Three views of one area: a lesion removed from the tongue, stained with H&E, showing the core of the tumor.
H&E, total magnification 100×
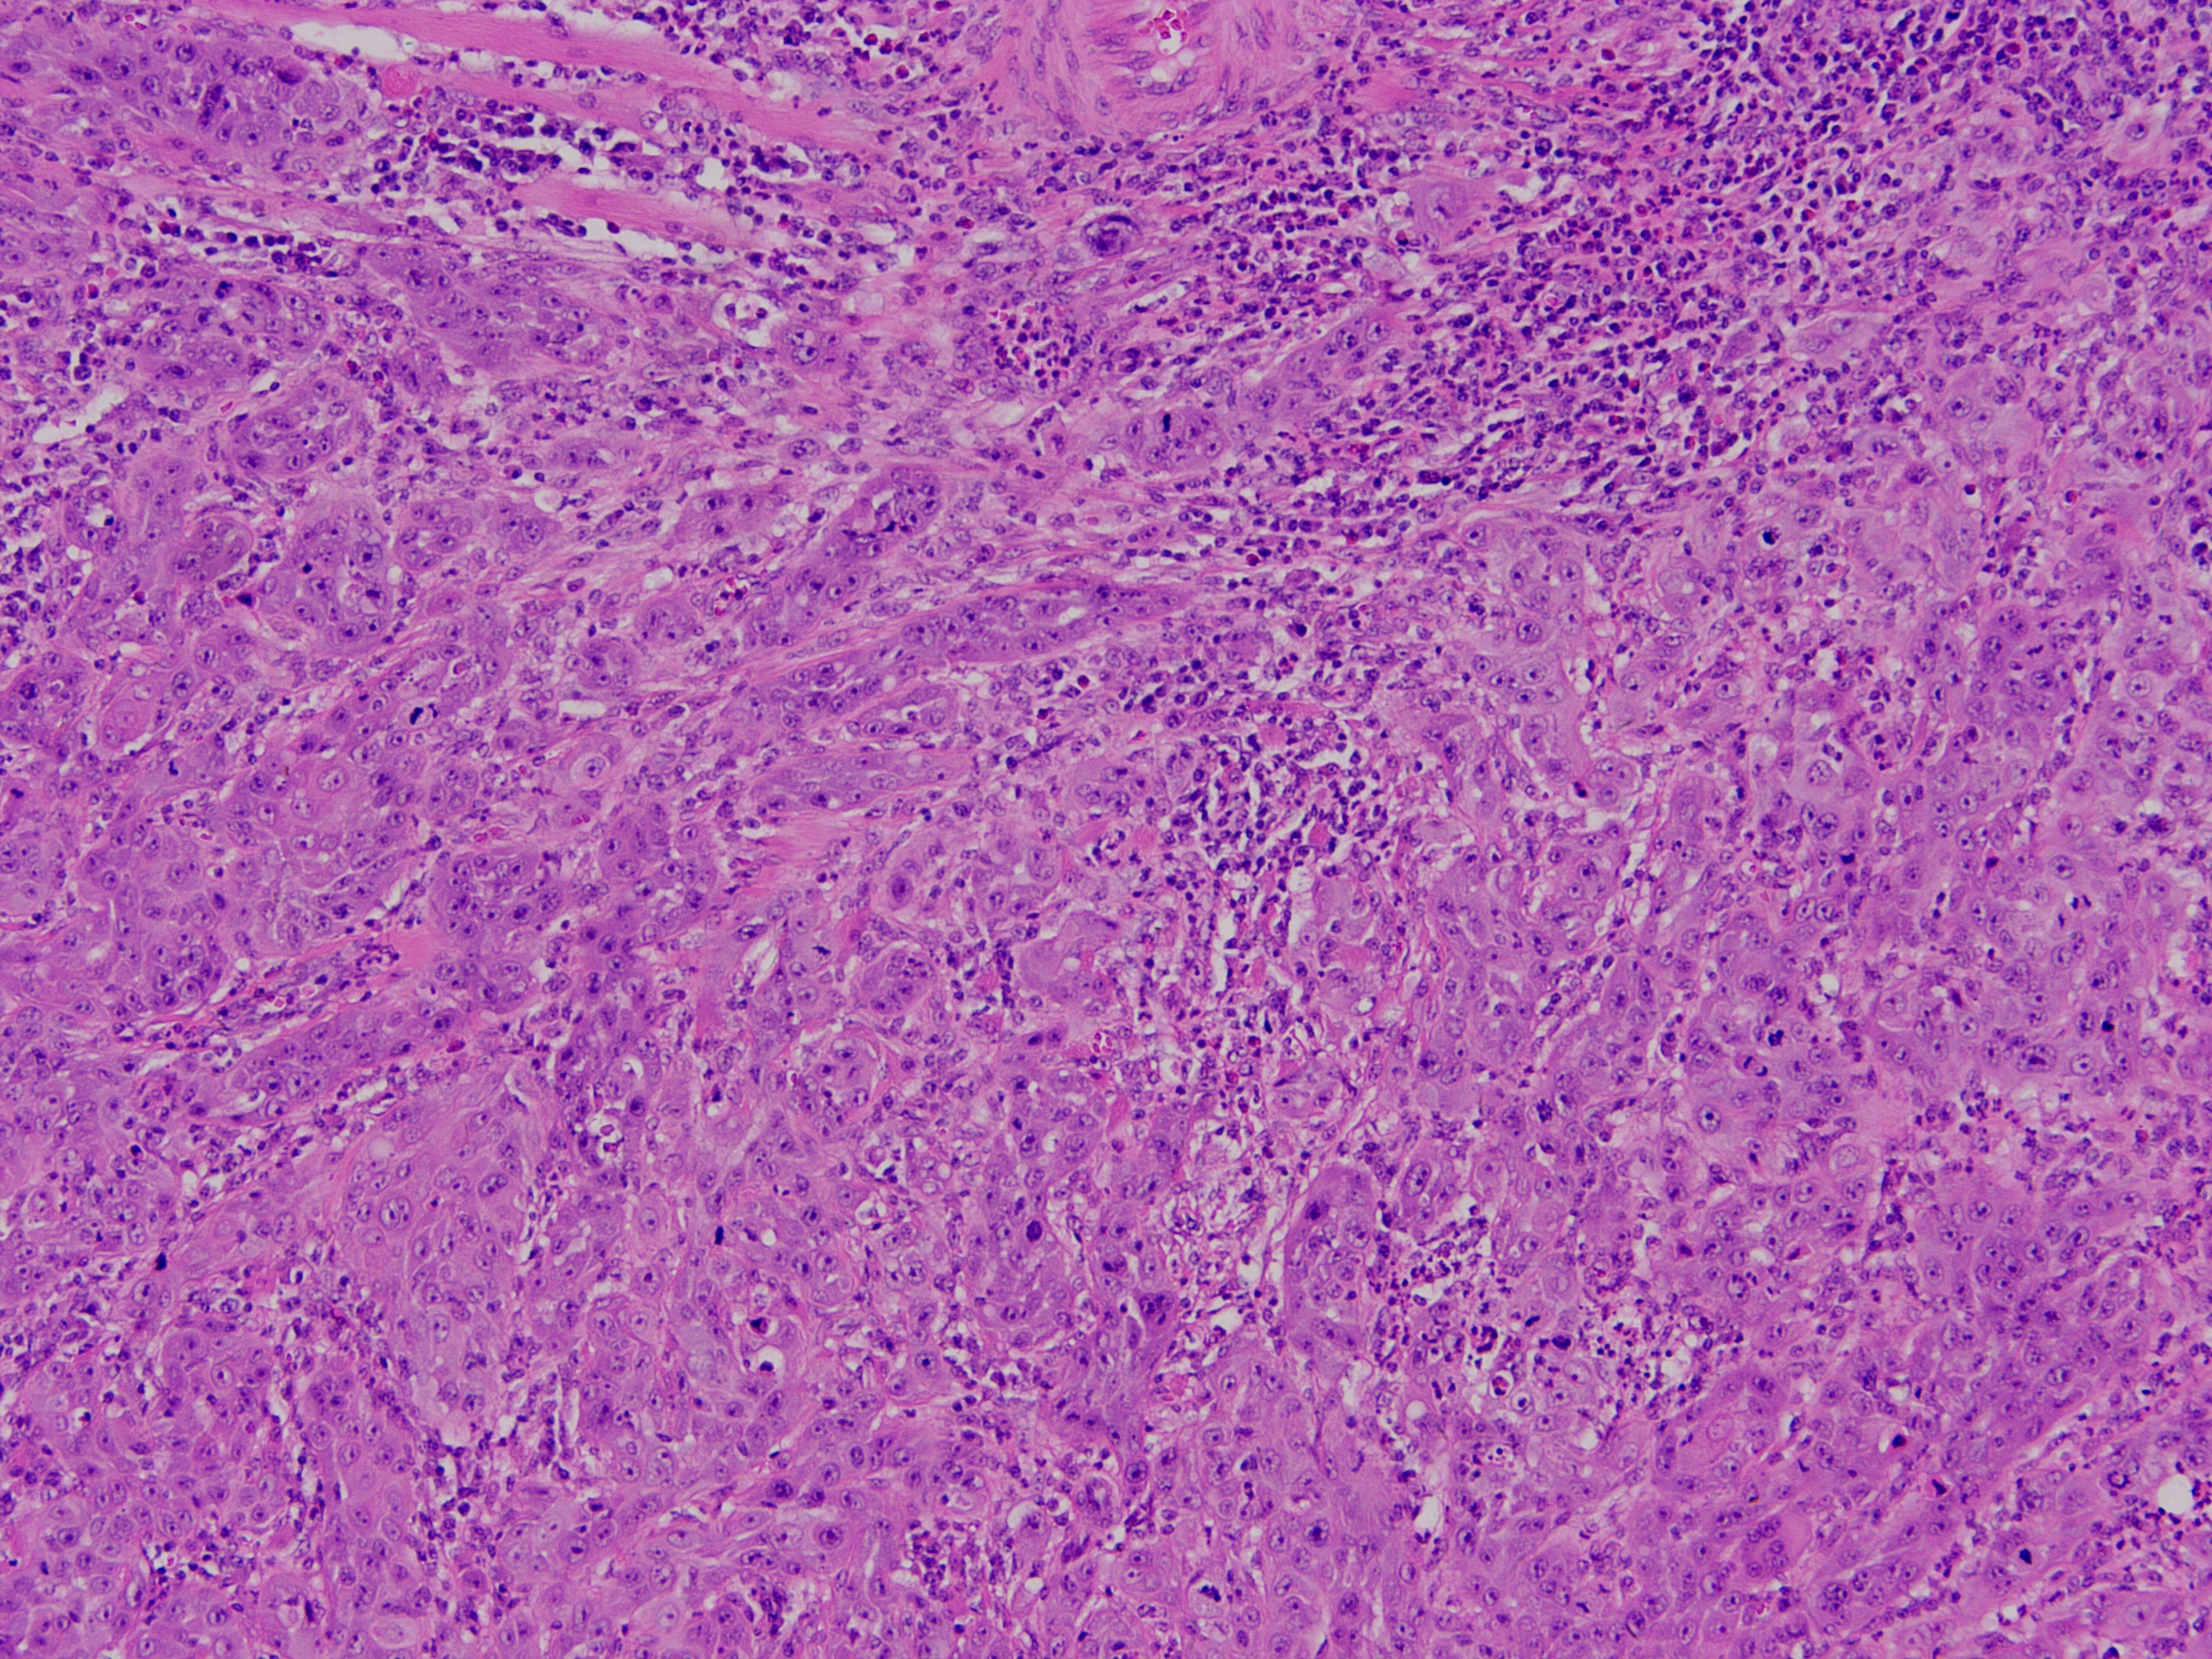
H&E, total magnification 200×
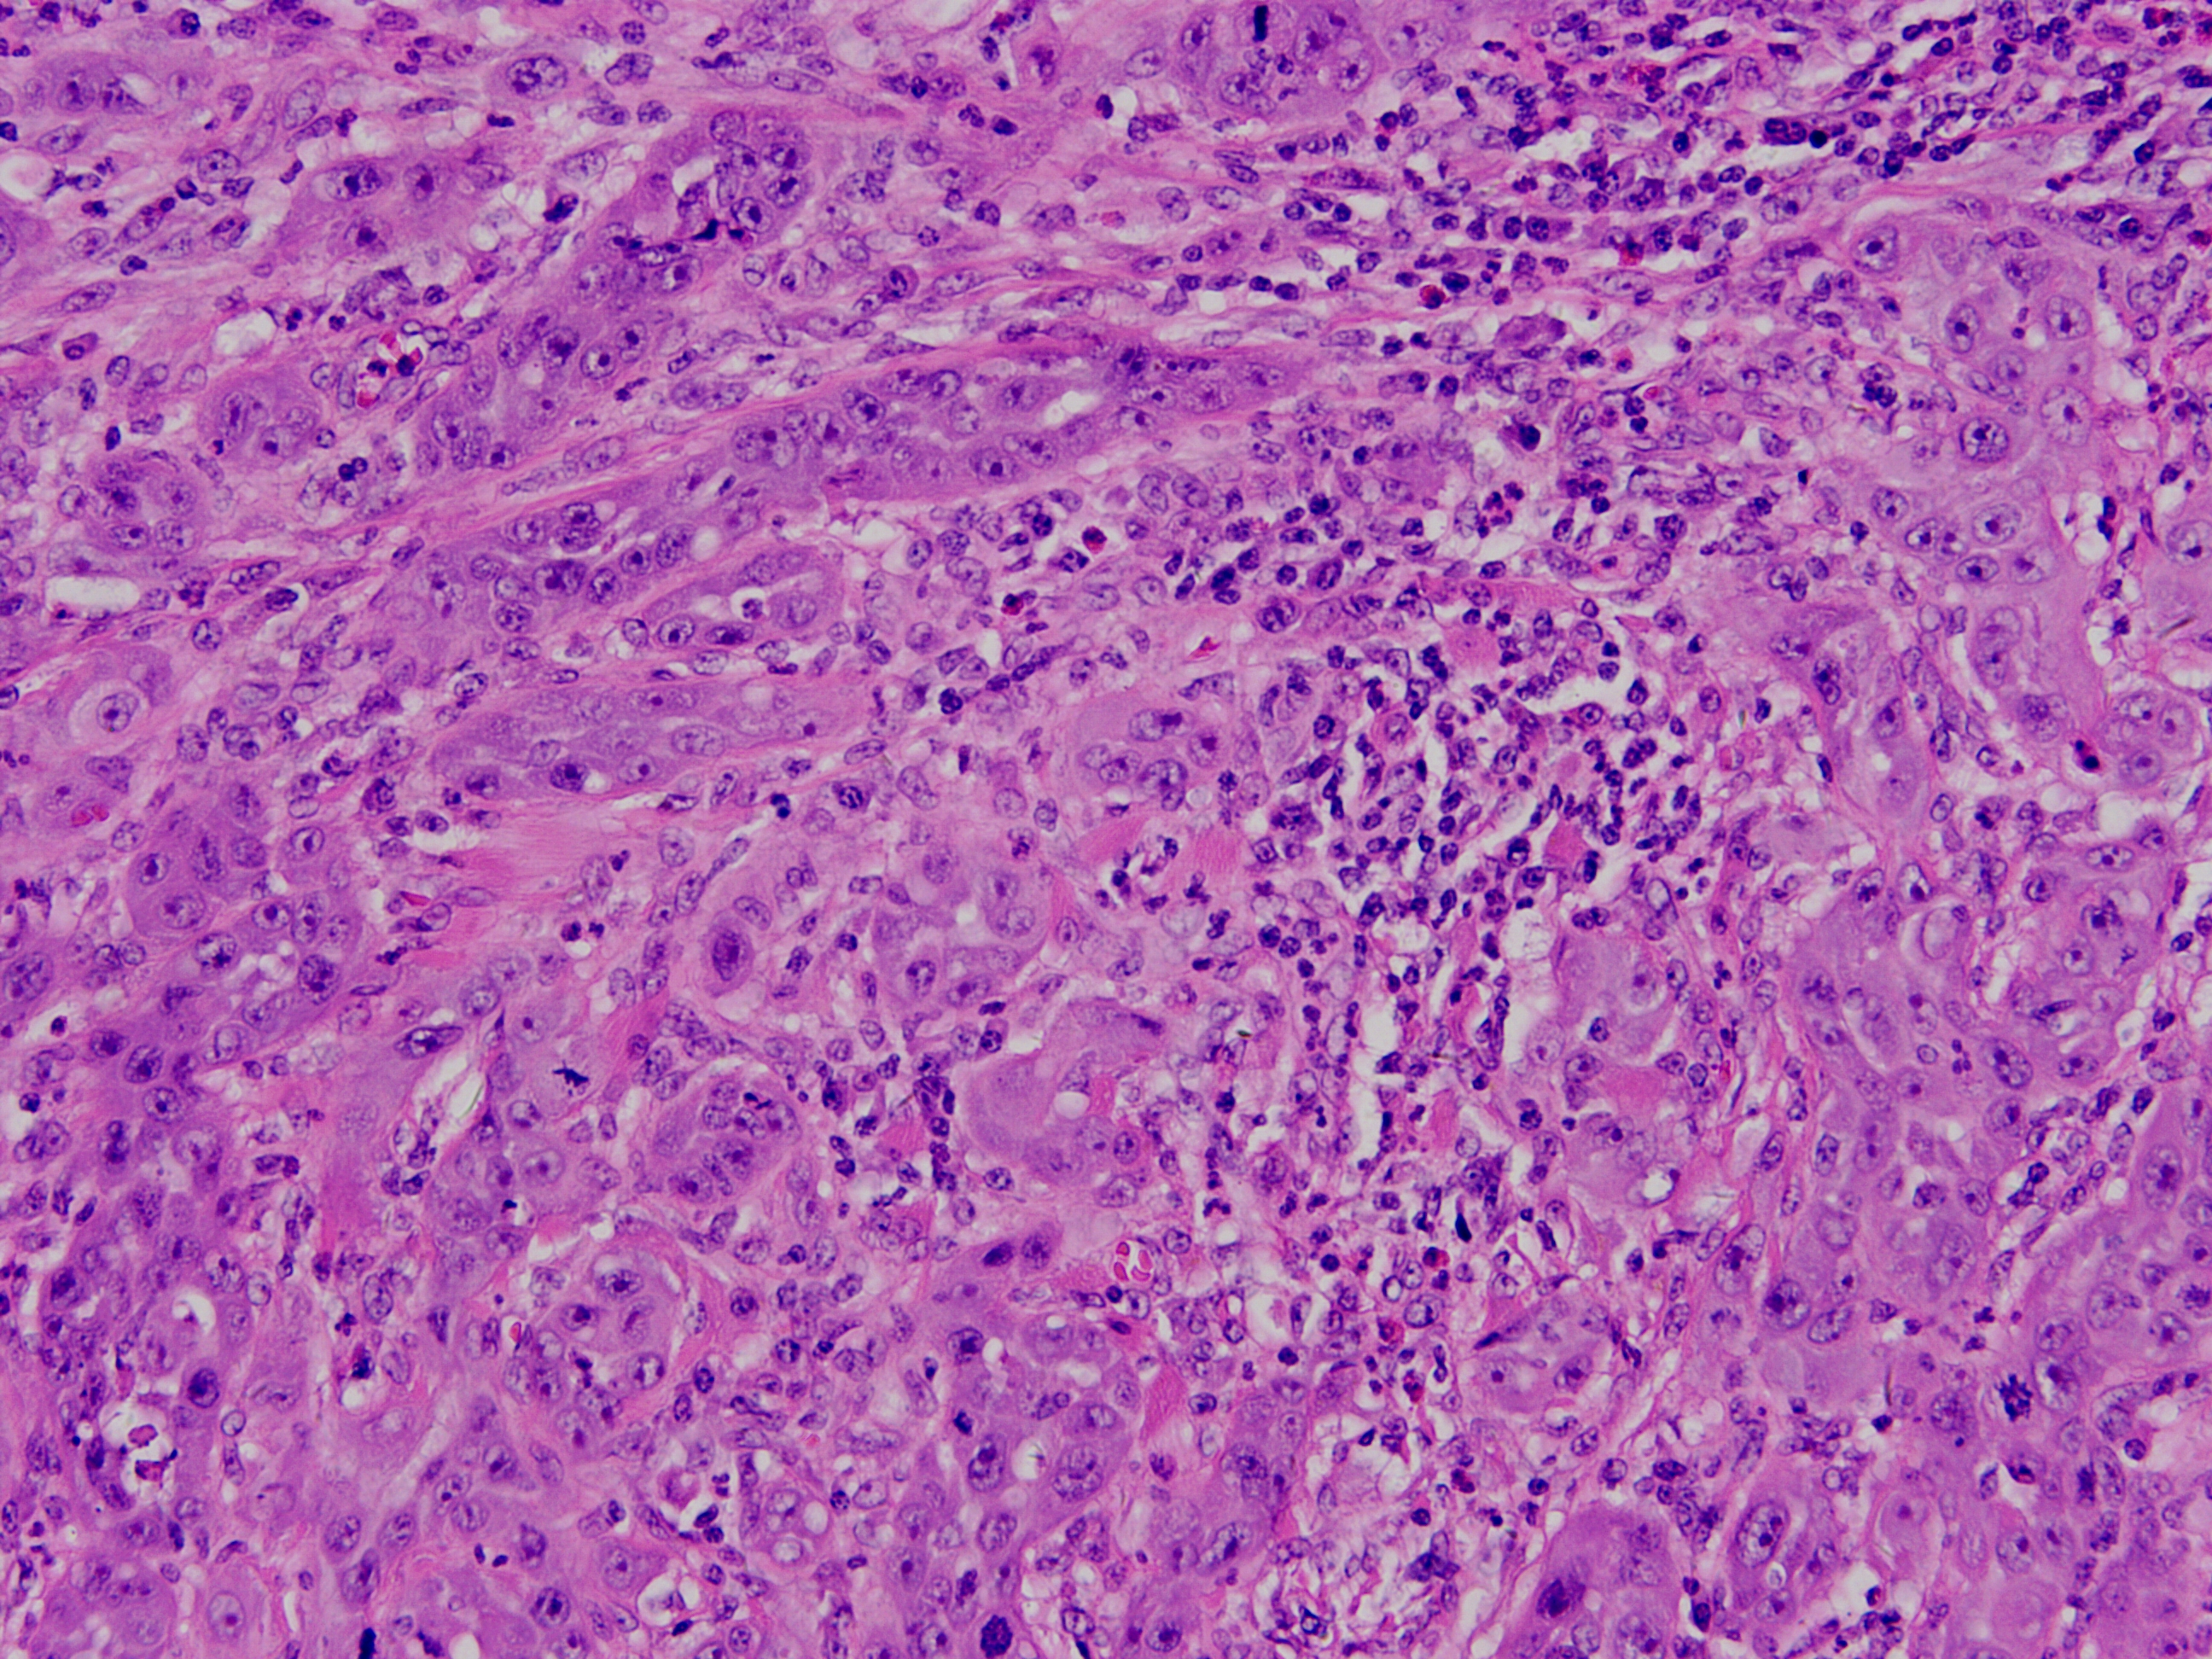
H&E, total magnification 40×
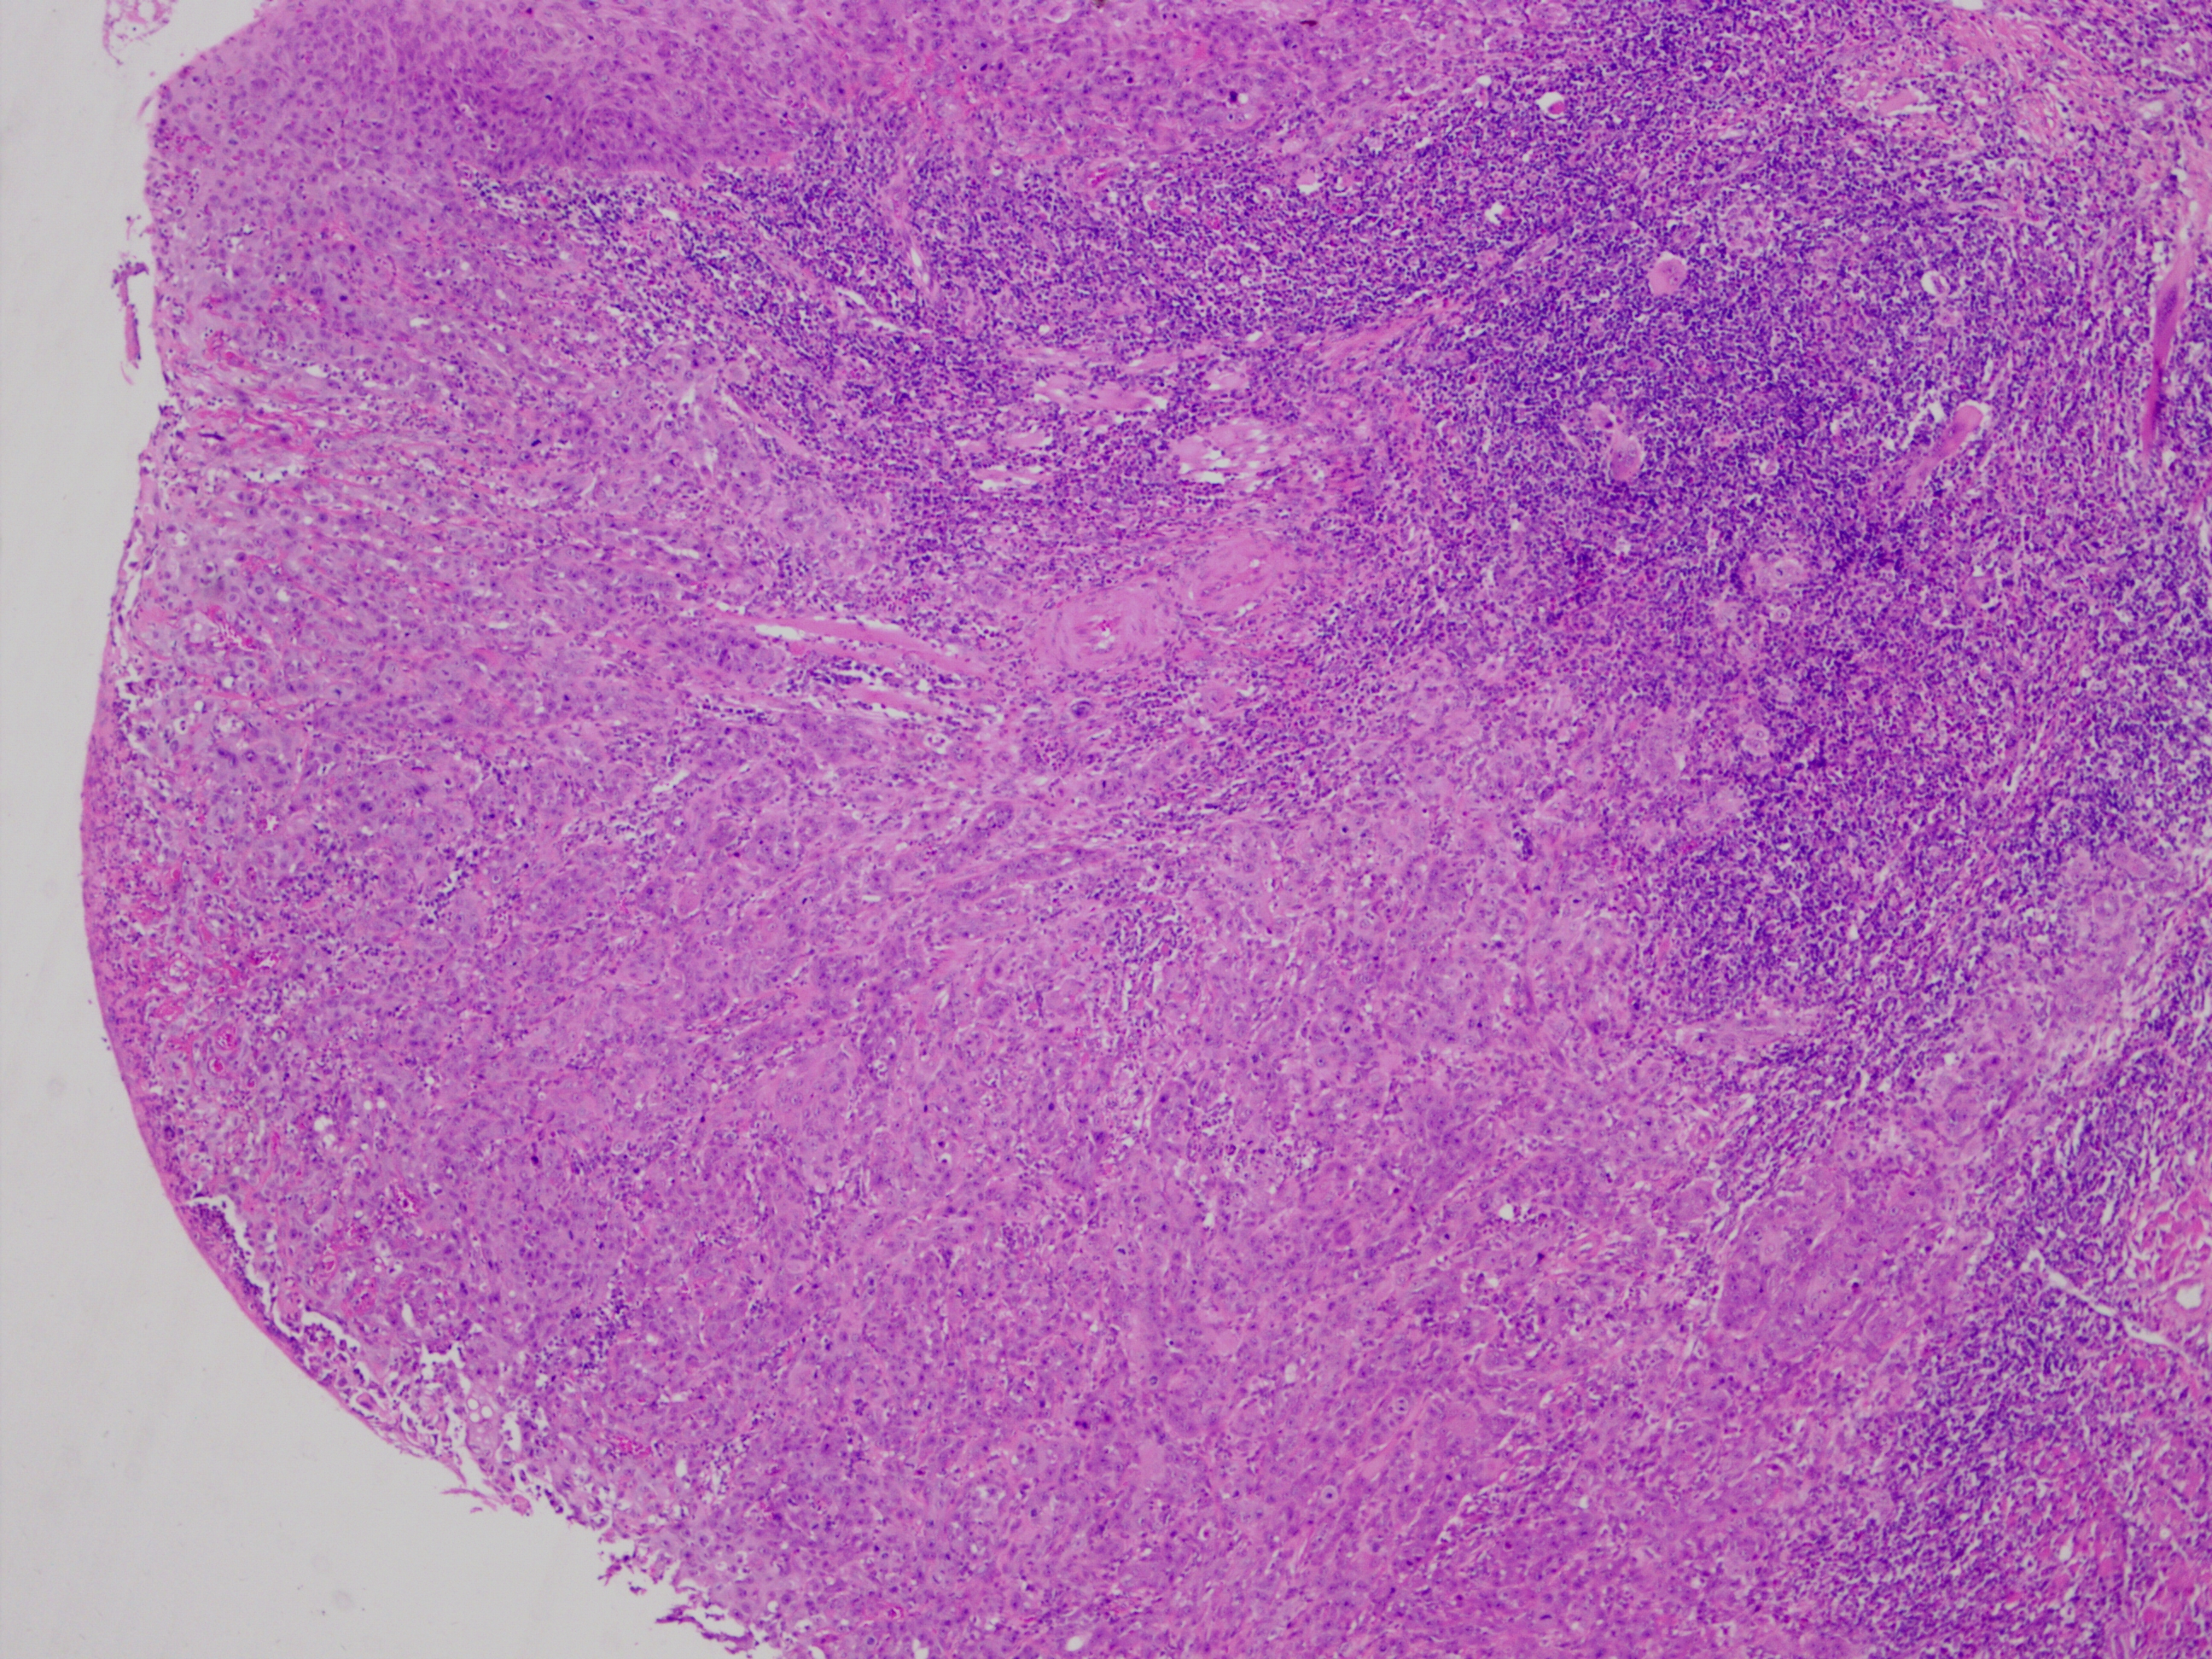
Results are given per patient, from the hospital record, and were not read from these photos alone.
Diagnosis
Squamous cell carcinoma, moderately differentiated.
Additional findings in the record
The record shows no perineural invasion, vascular invasion or regional lymph node metastasis. The record gives the surgical margin as negative.